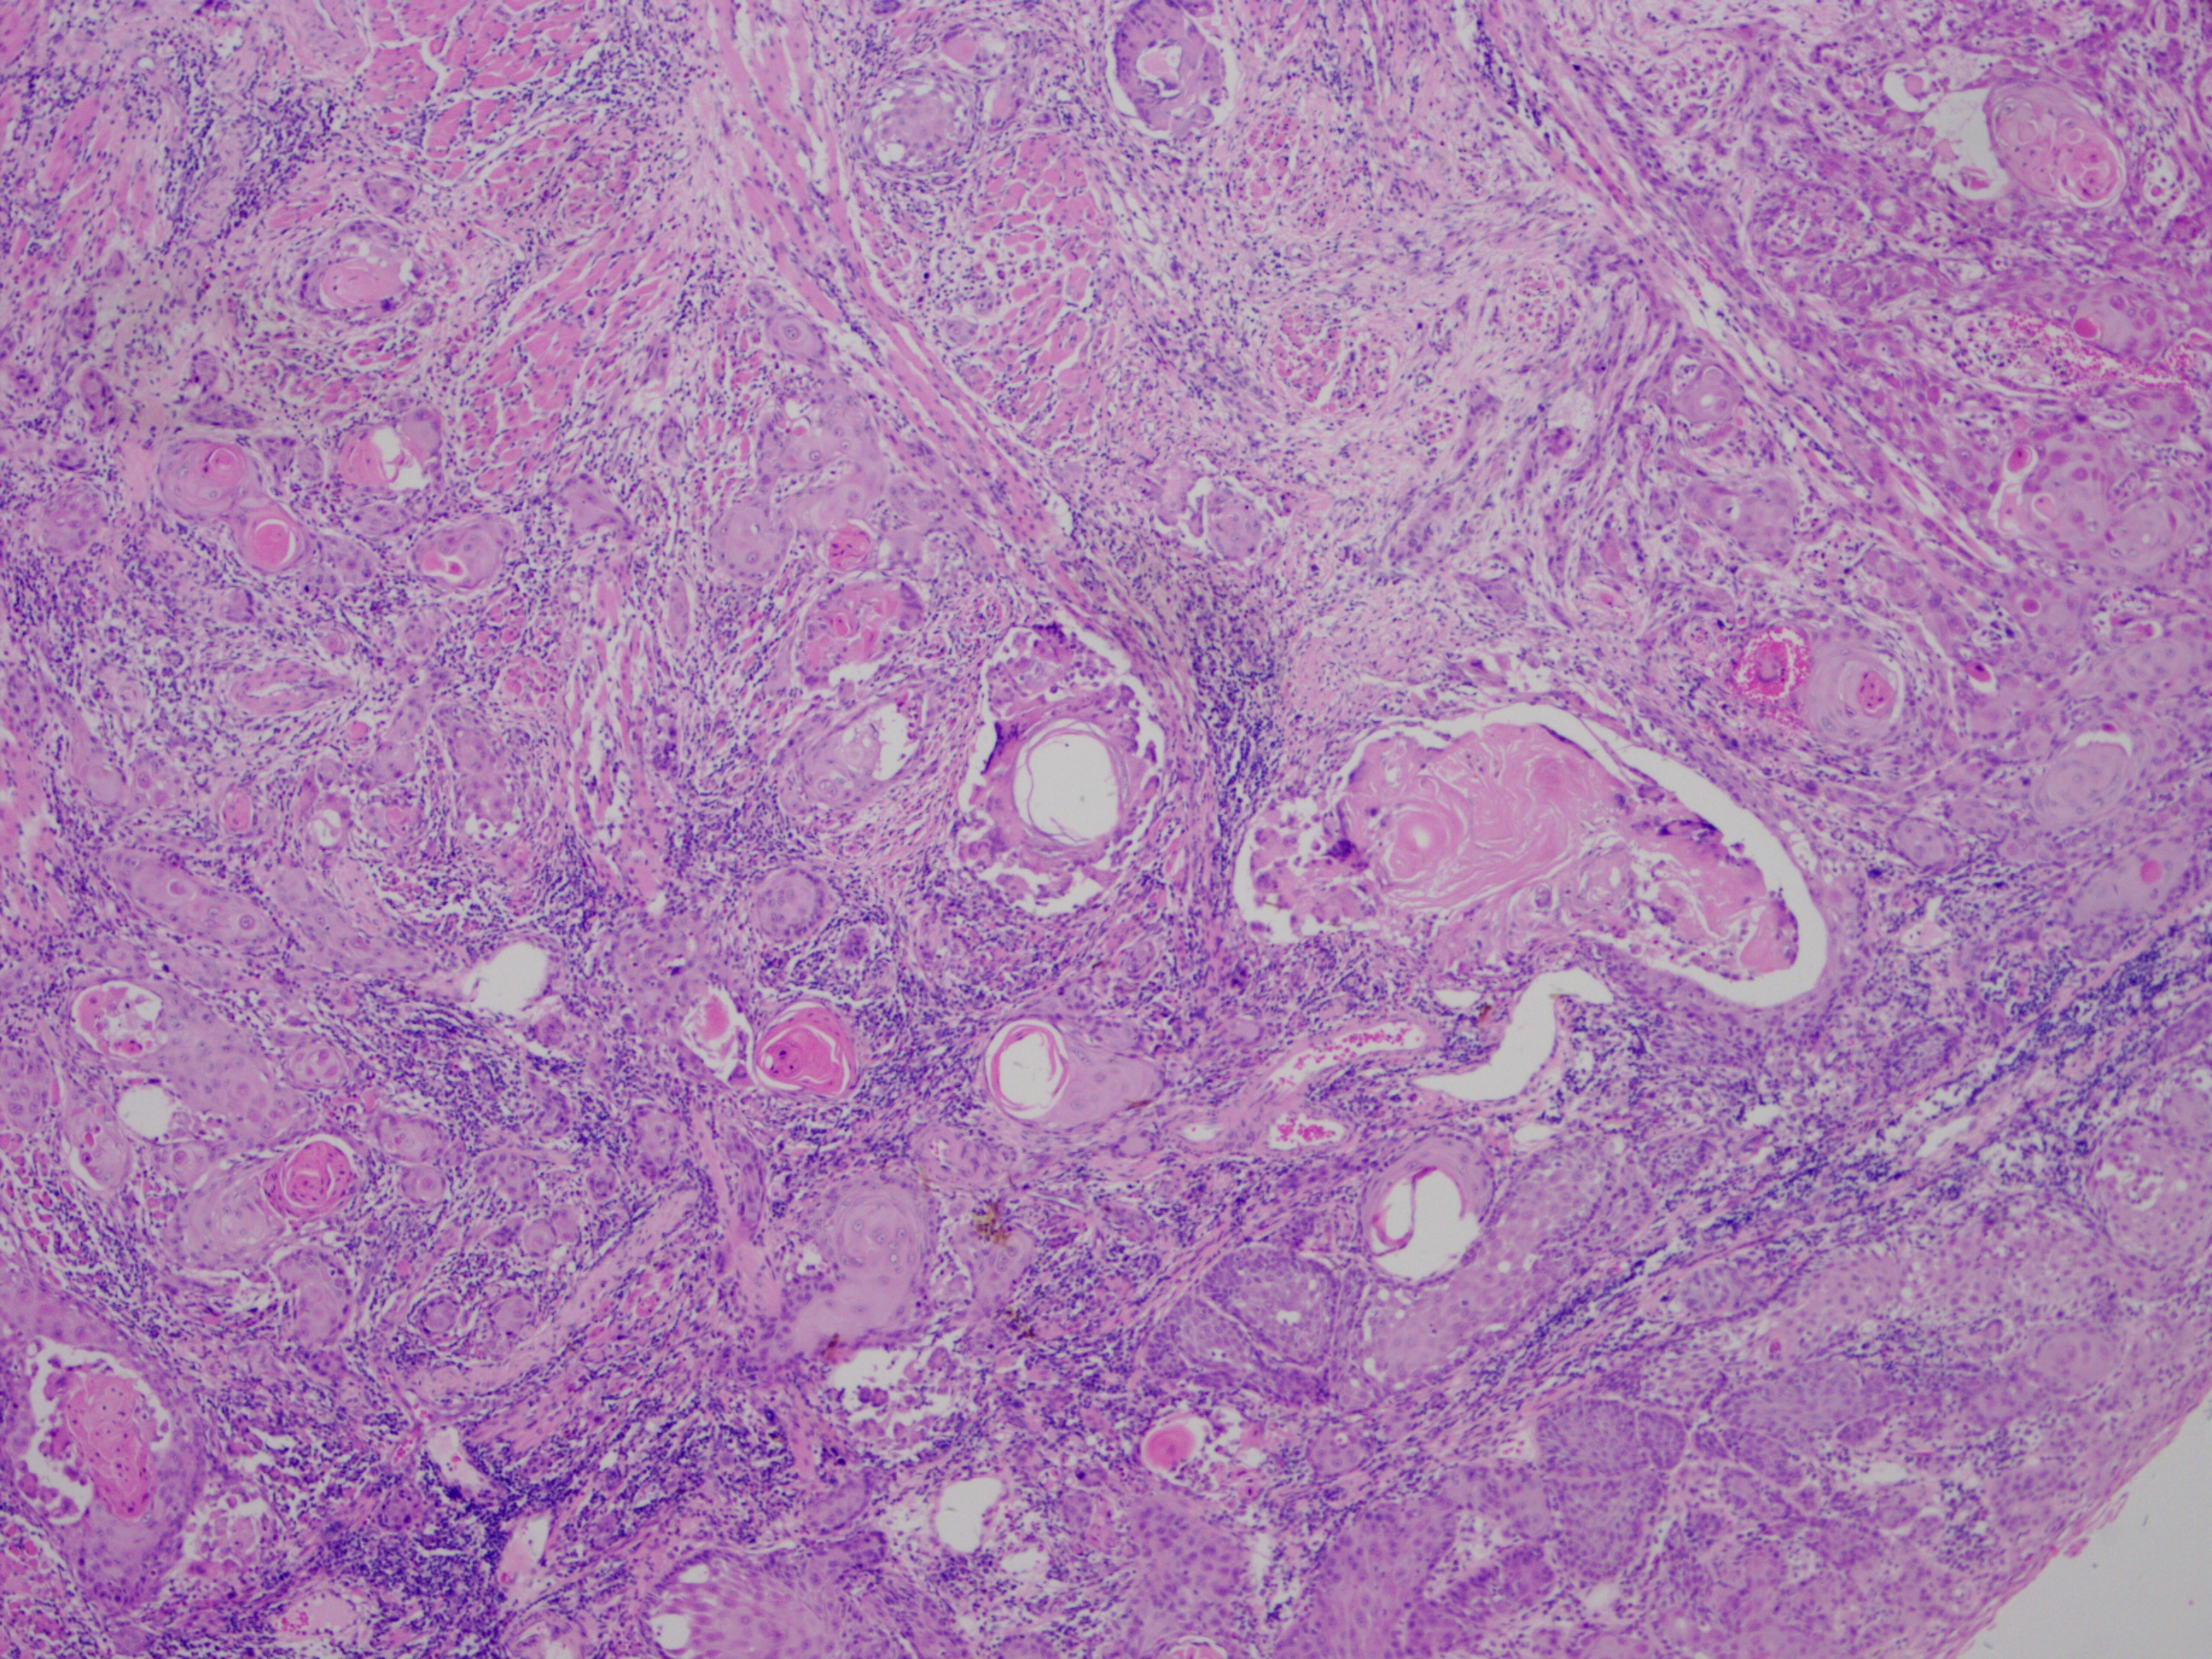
Above: ×40.
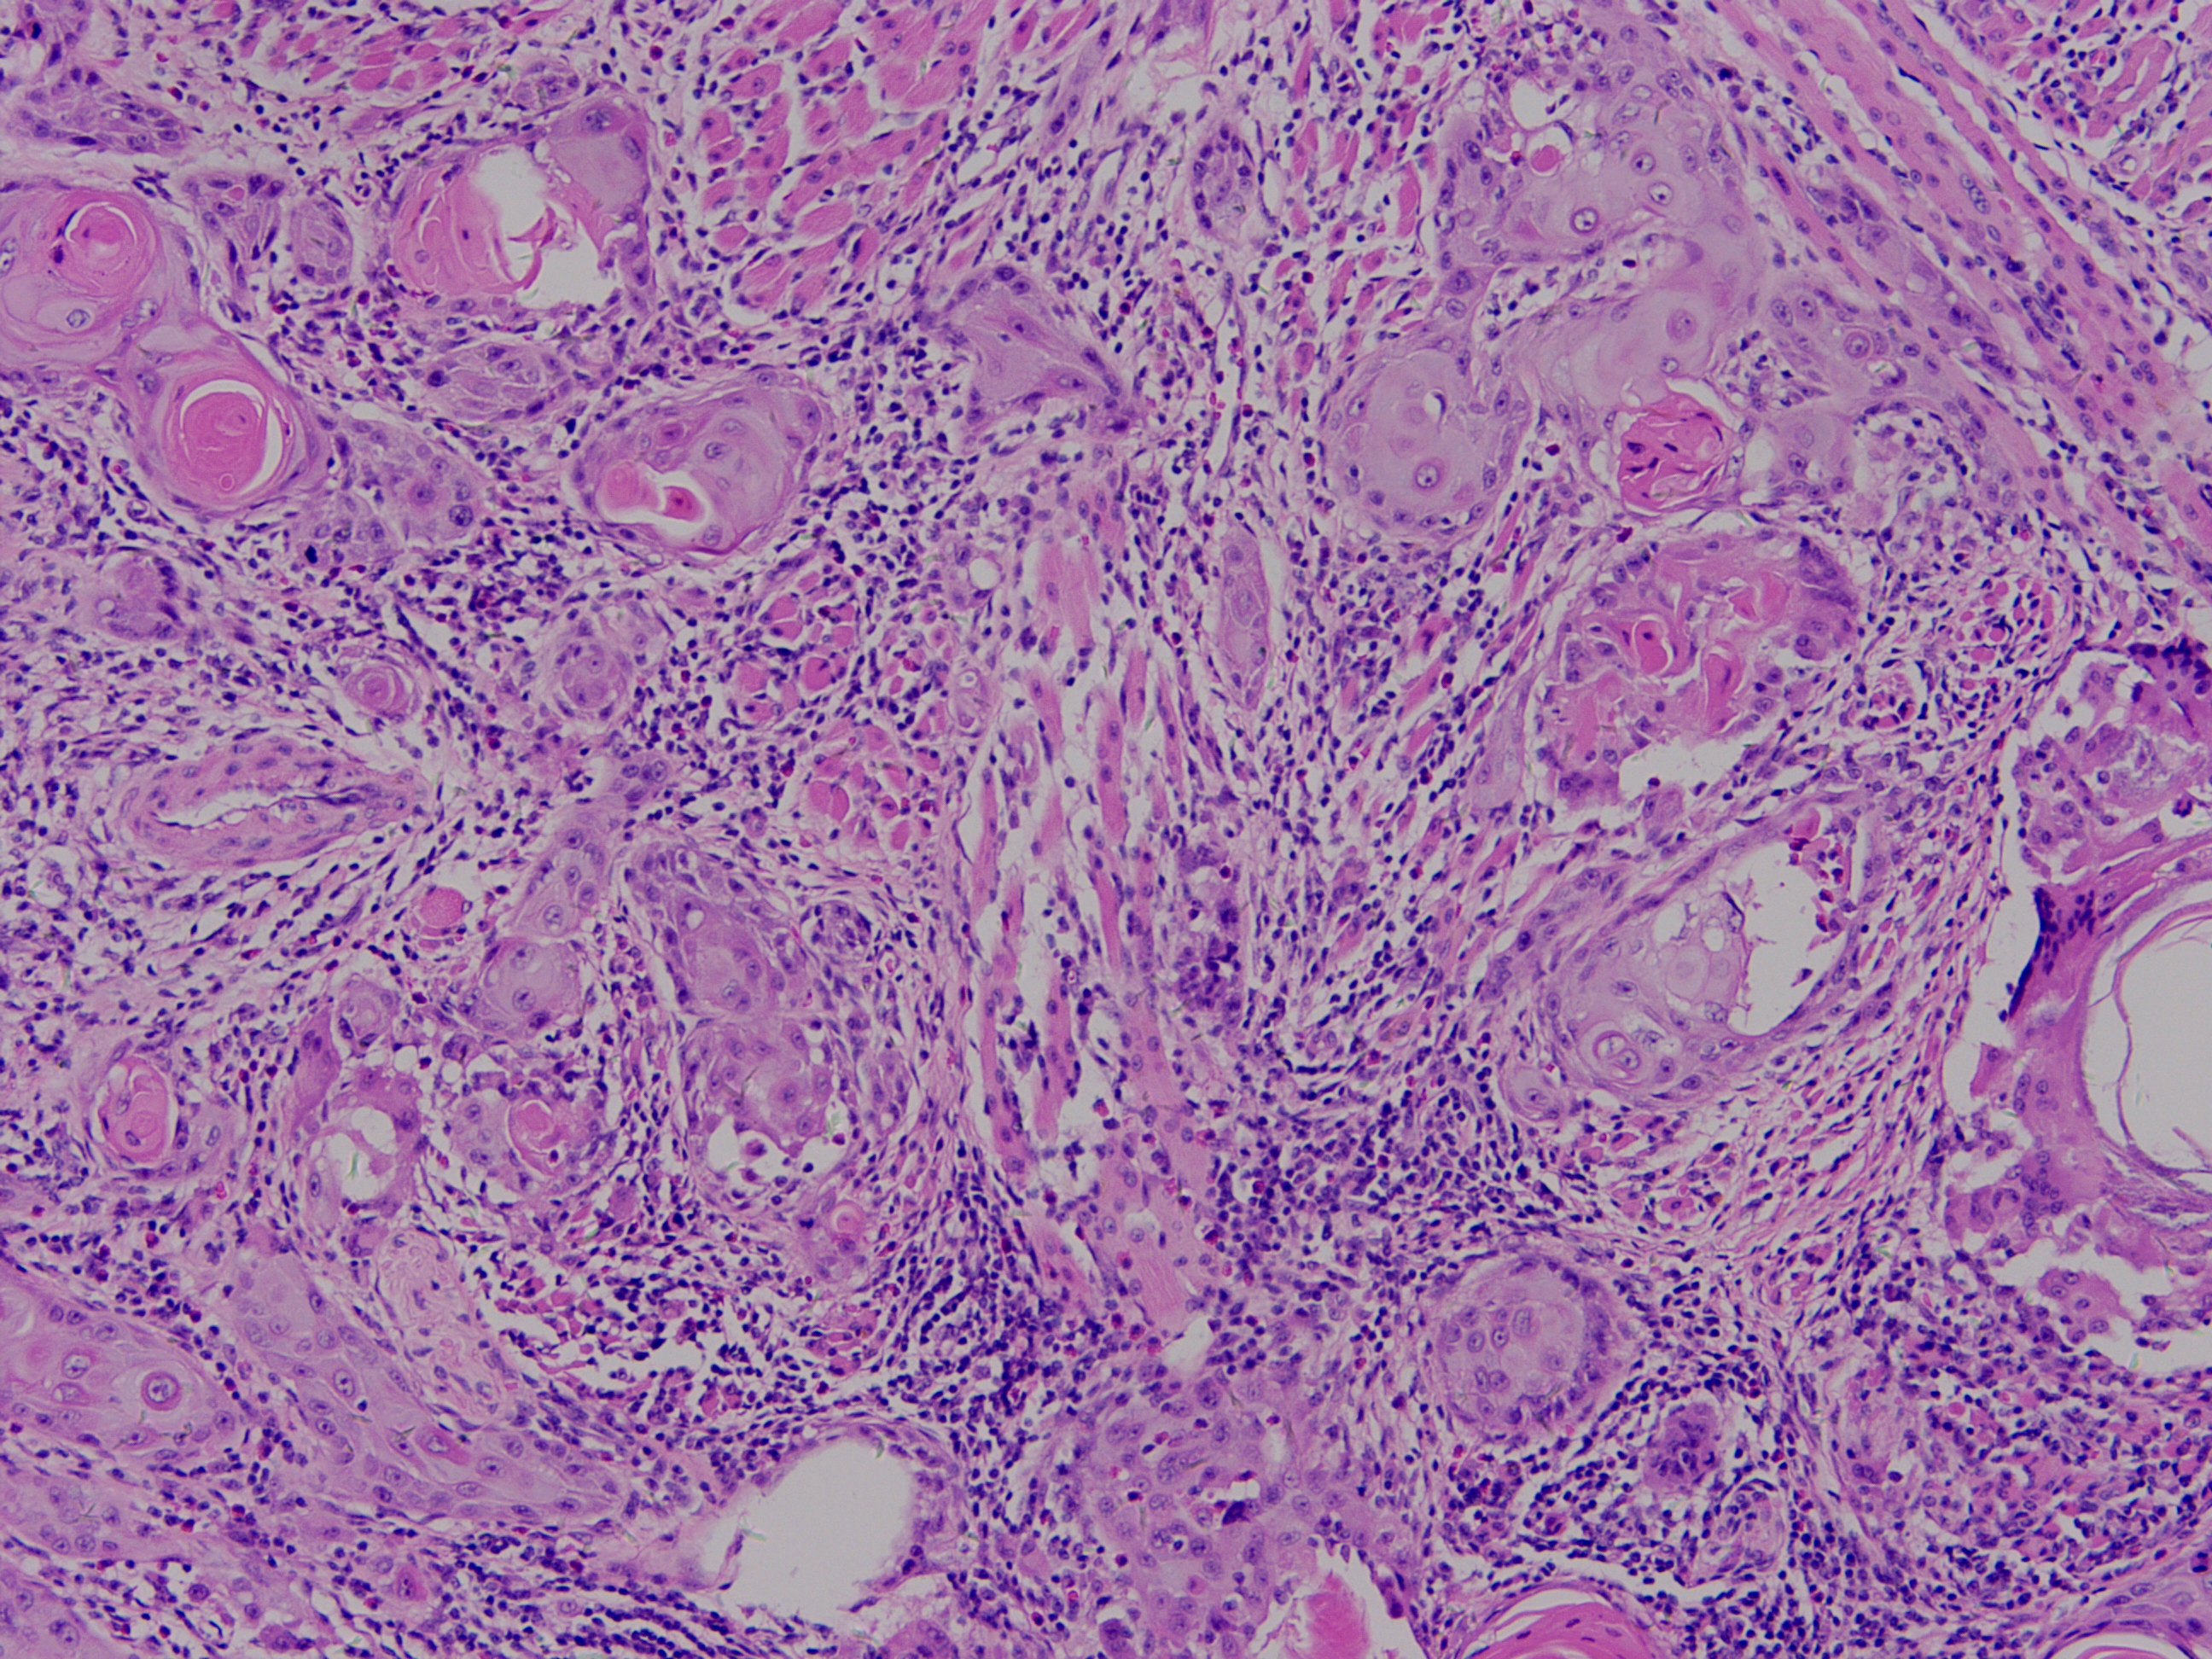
Above: ×100.
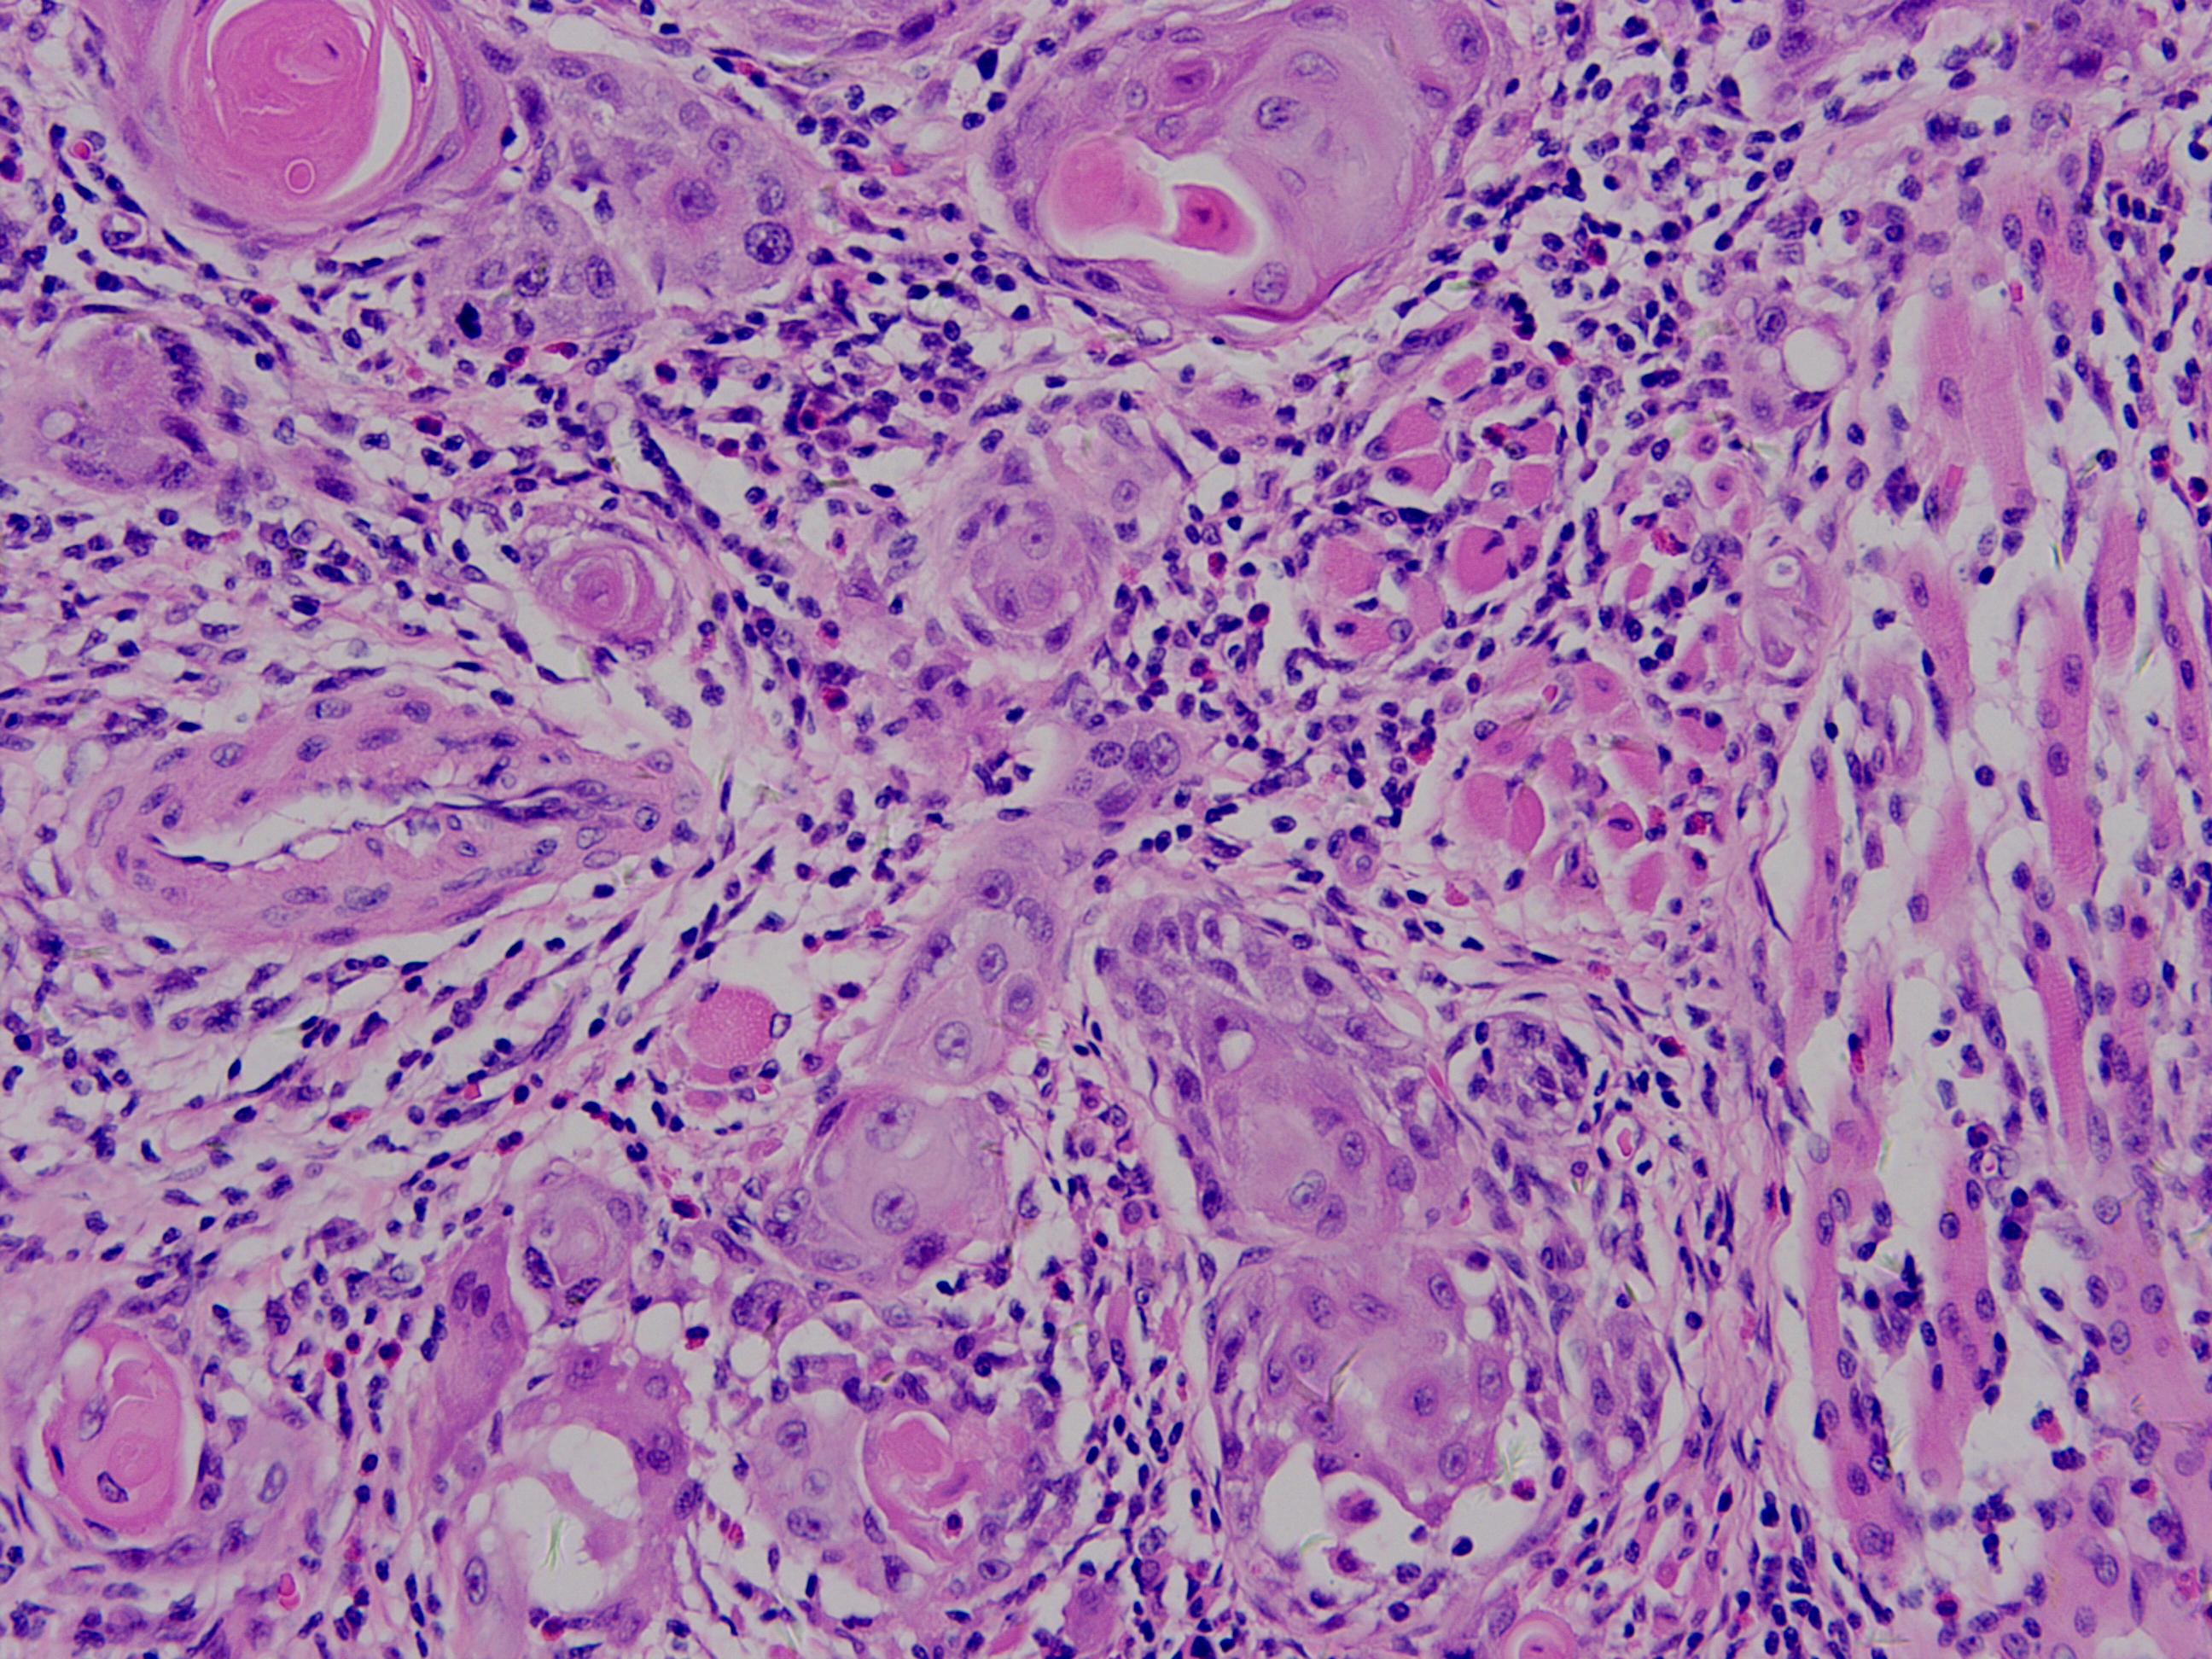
Above: ×200.
Formalin-fixed, paraffin-embedded tissue from the tongue, stained with H&E; three views of one area from the core of the tumor.
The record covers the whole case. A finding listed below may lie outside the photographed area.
Diagnosis: squamous cell carcinoma
Tumor differentiation: moderately differentiated
Perineural invasion (PNI): none recorded
Vascular invasion: none recorded
Regional lymph node metastasis: yes
Resection margin: clear of tumor